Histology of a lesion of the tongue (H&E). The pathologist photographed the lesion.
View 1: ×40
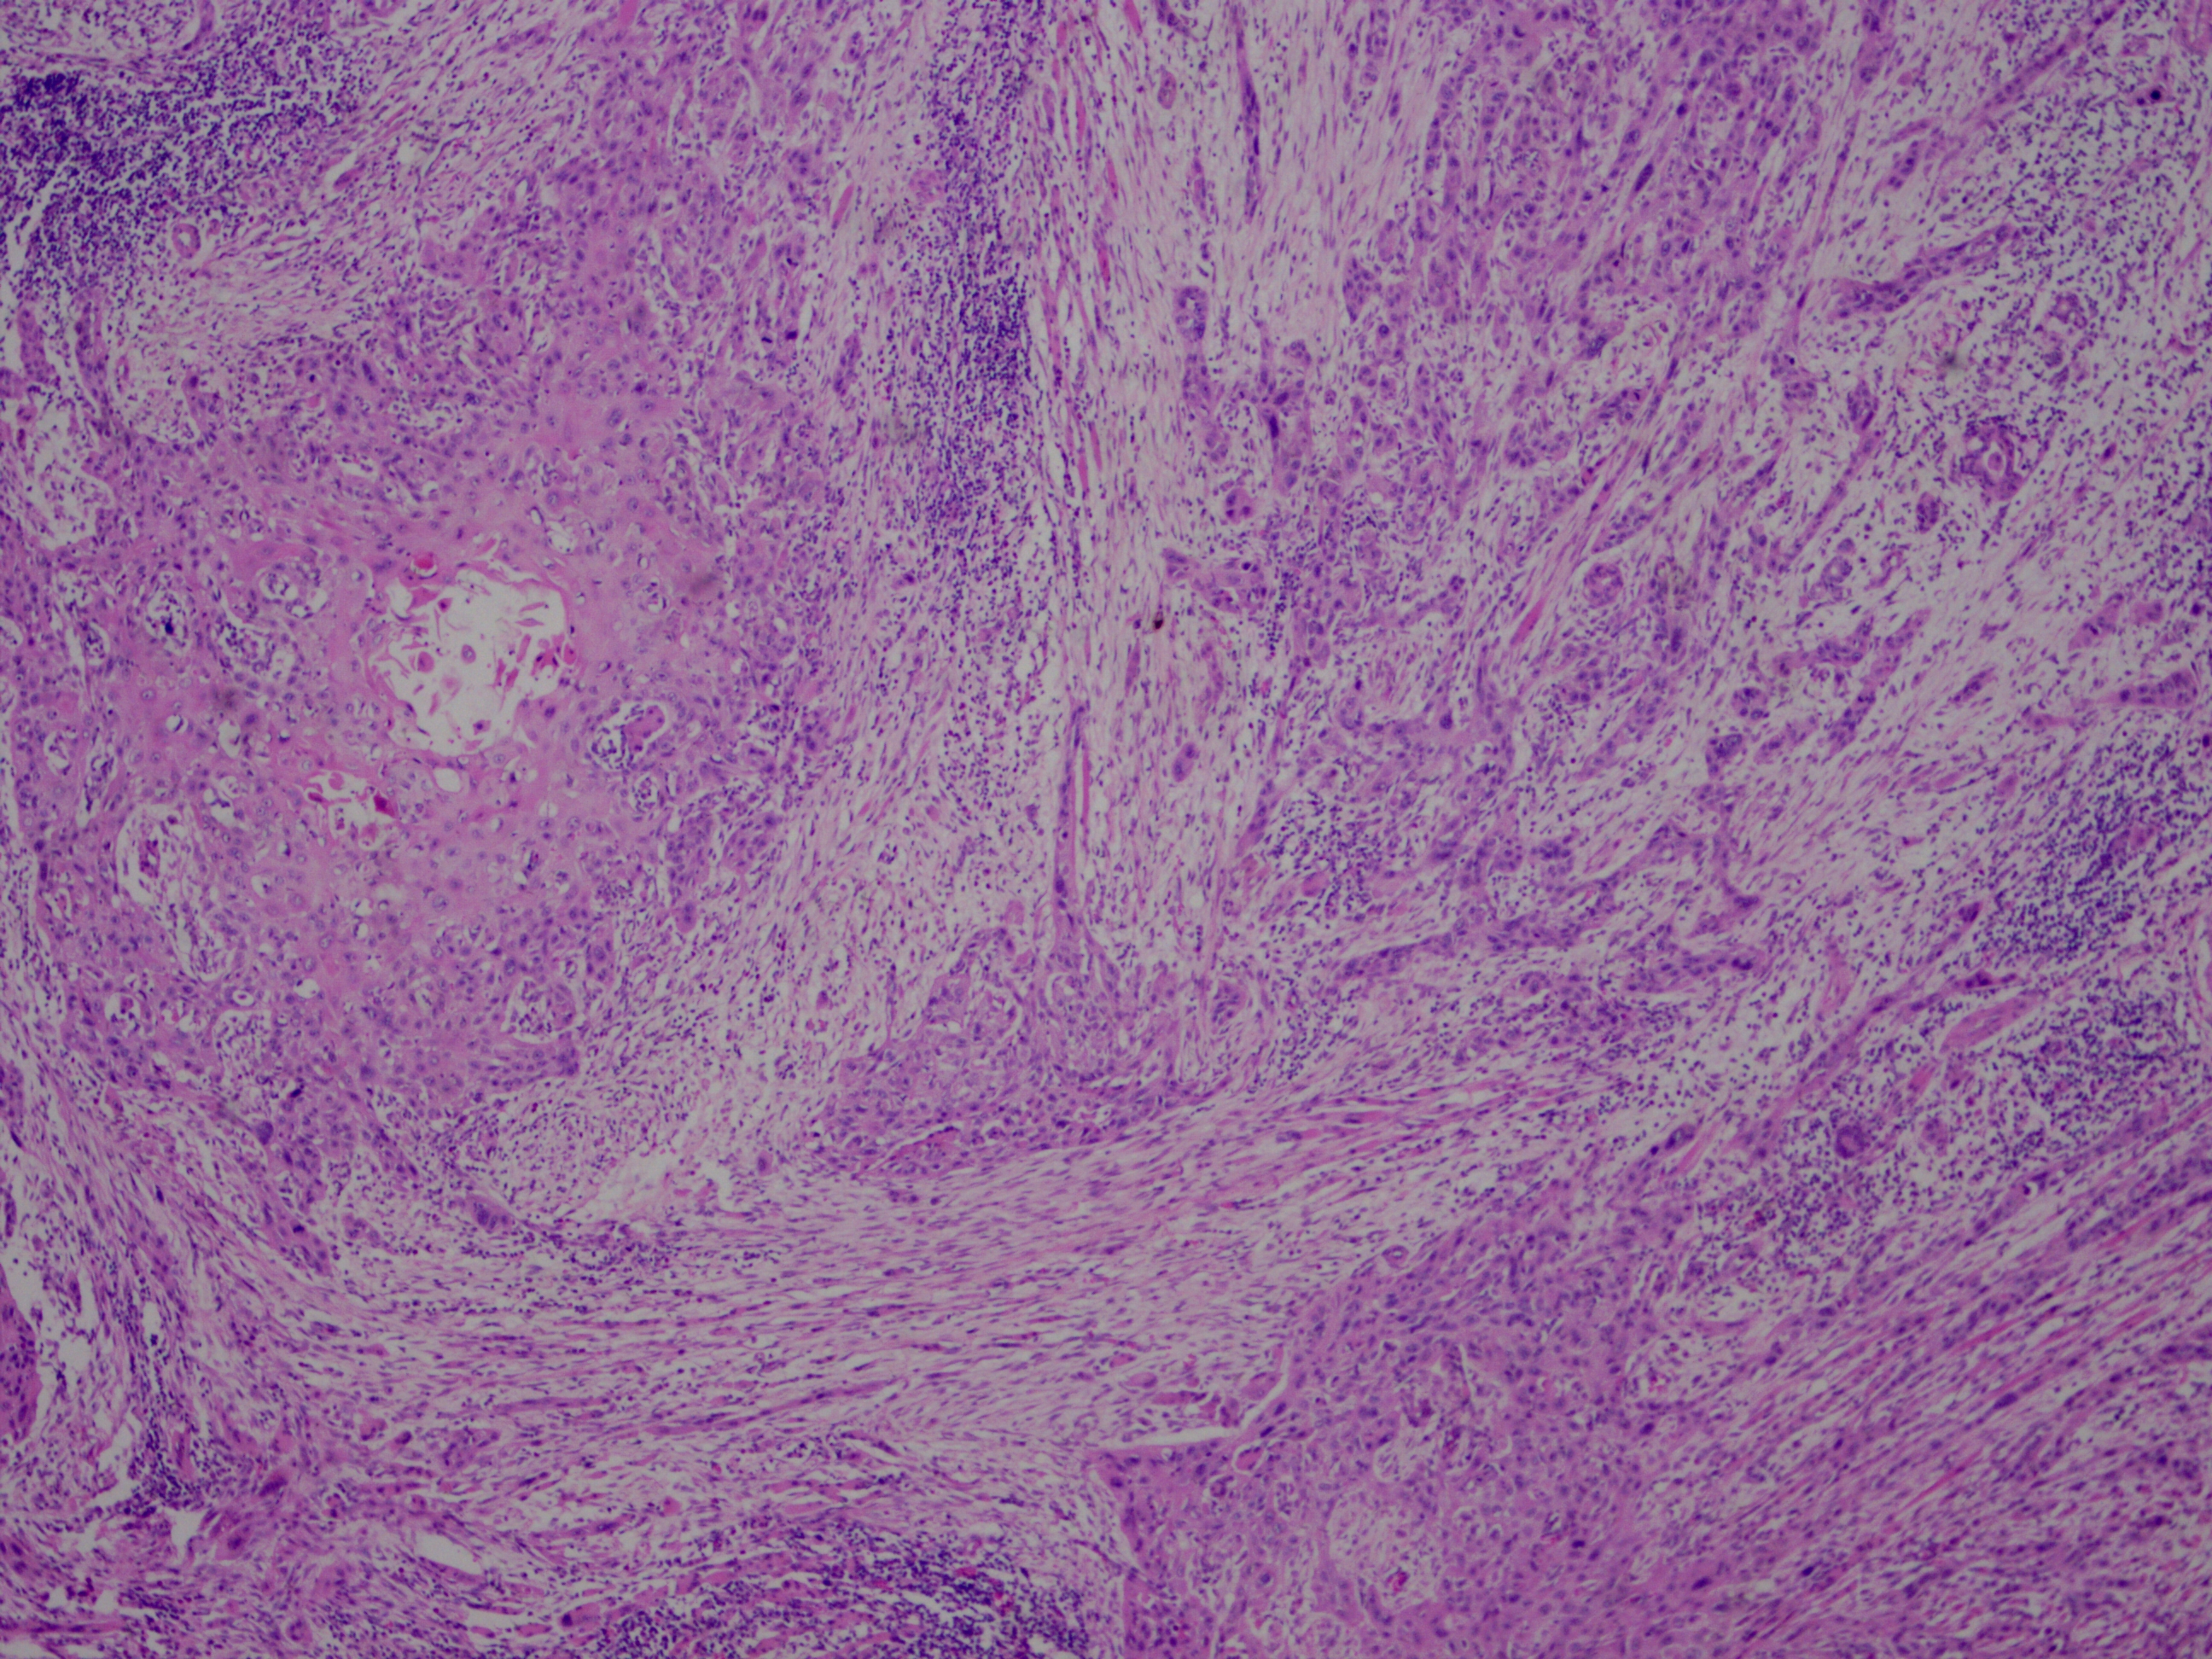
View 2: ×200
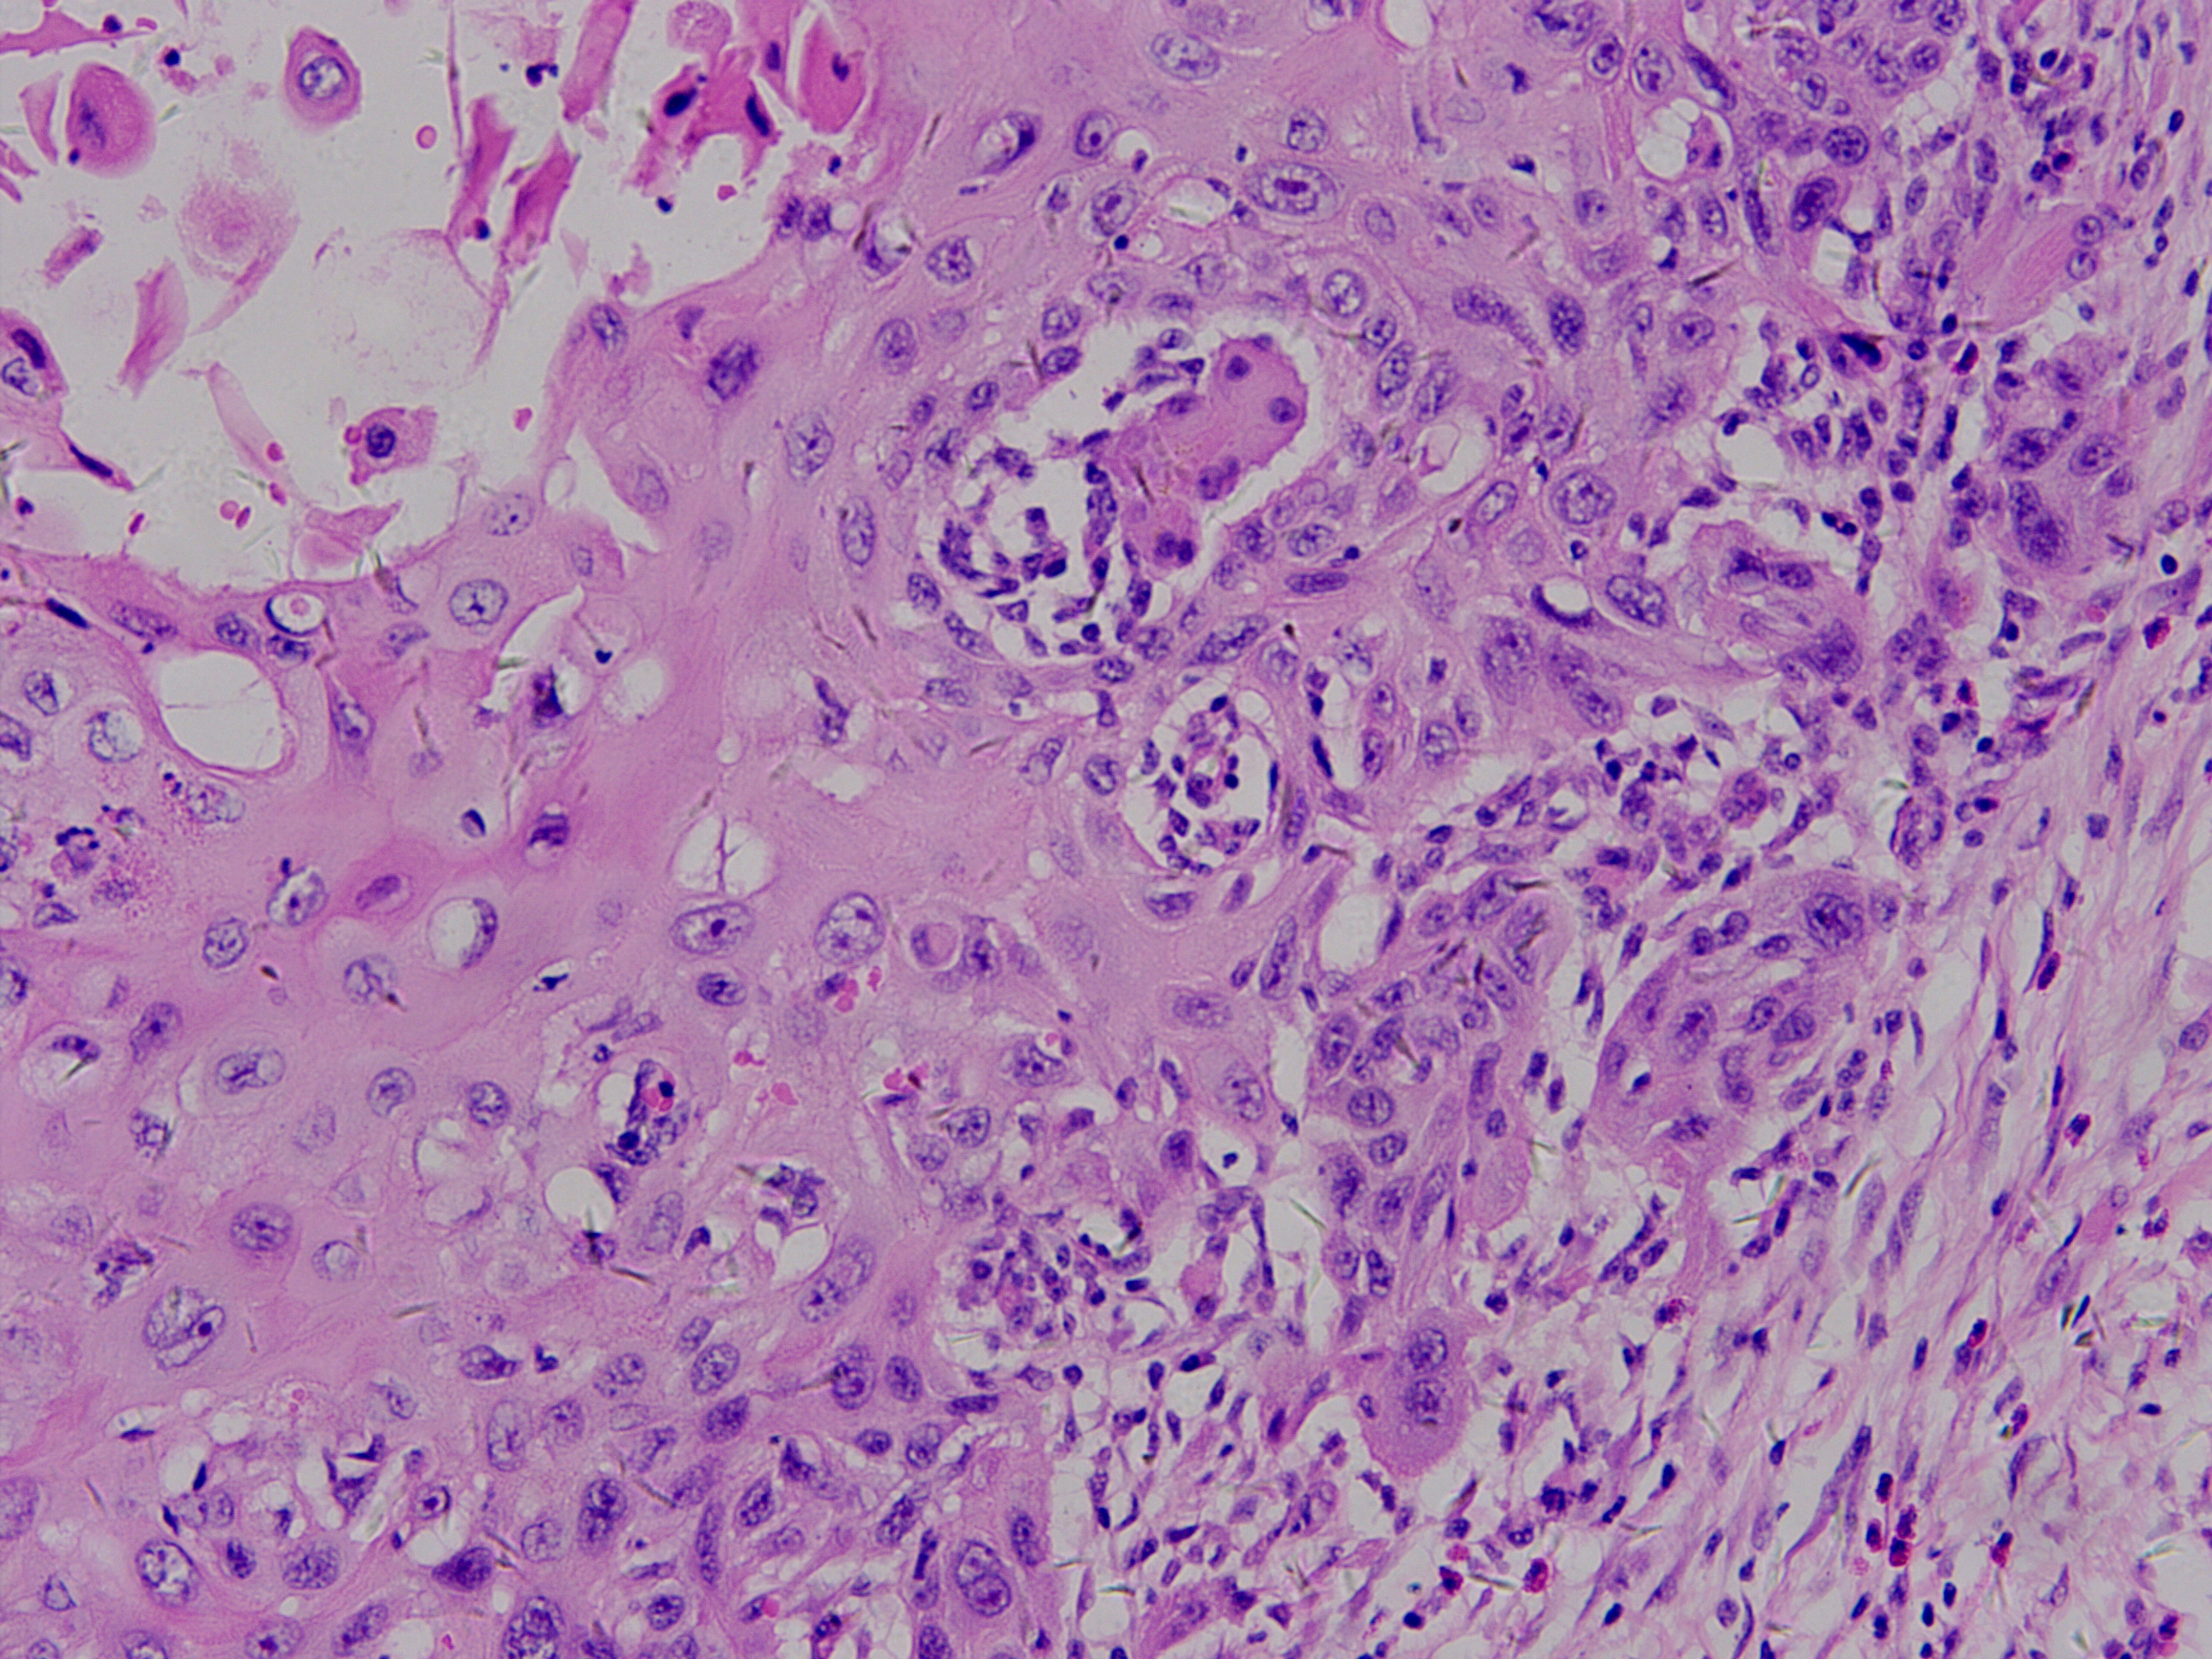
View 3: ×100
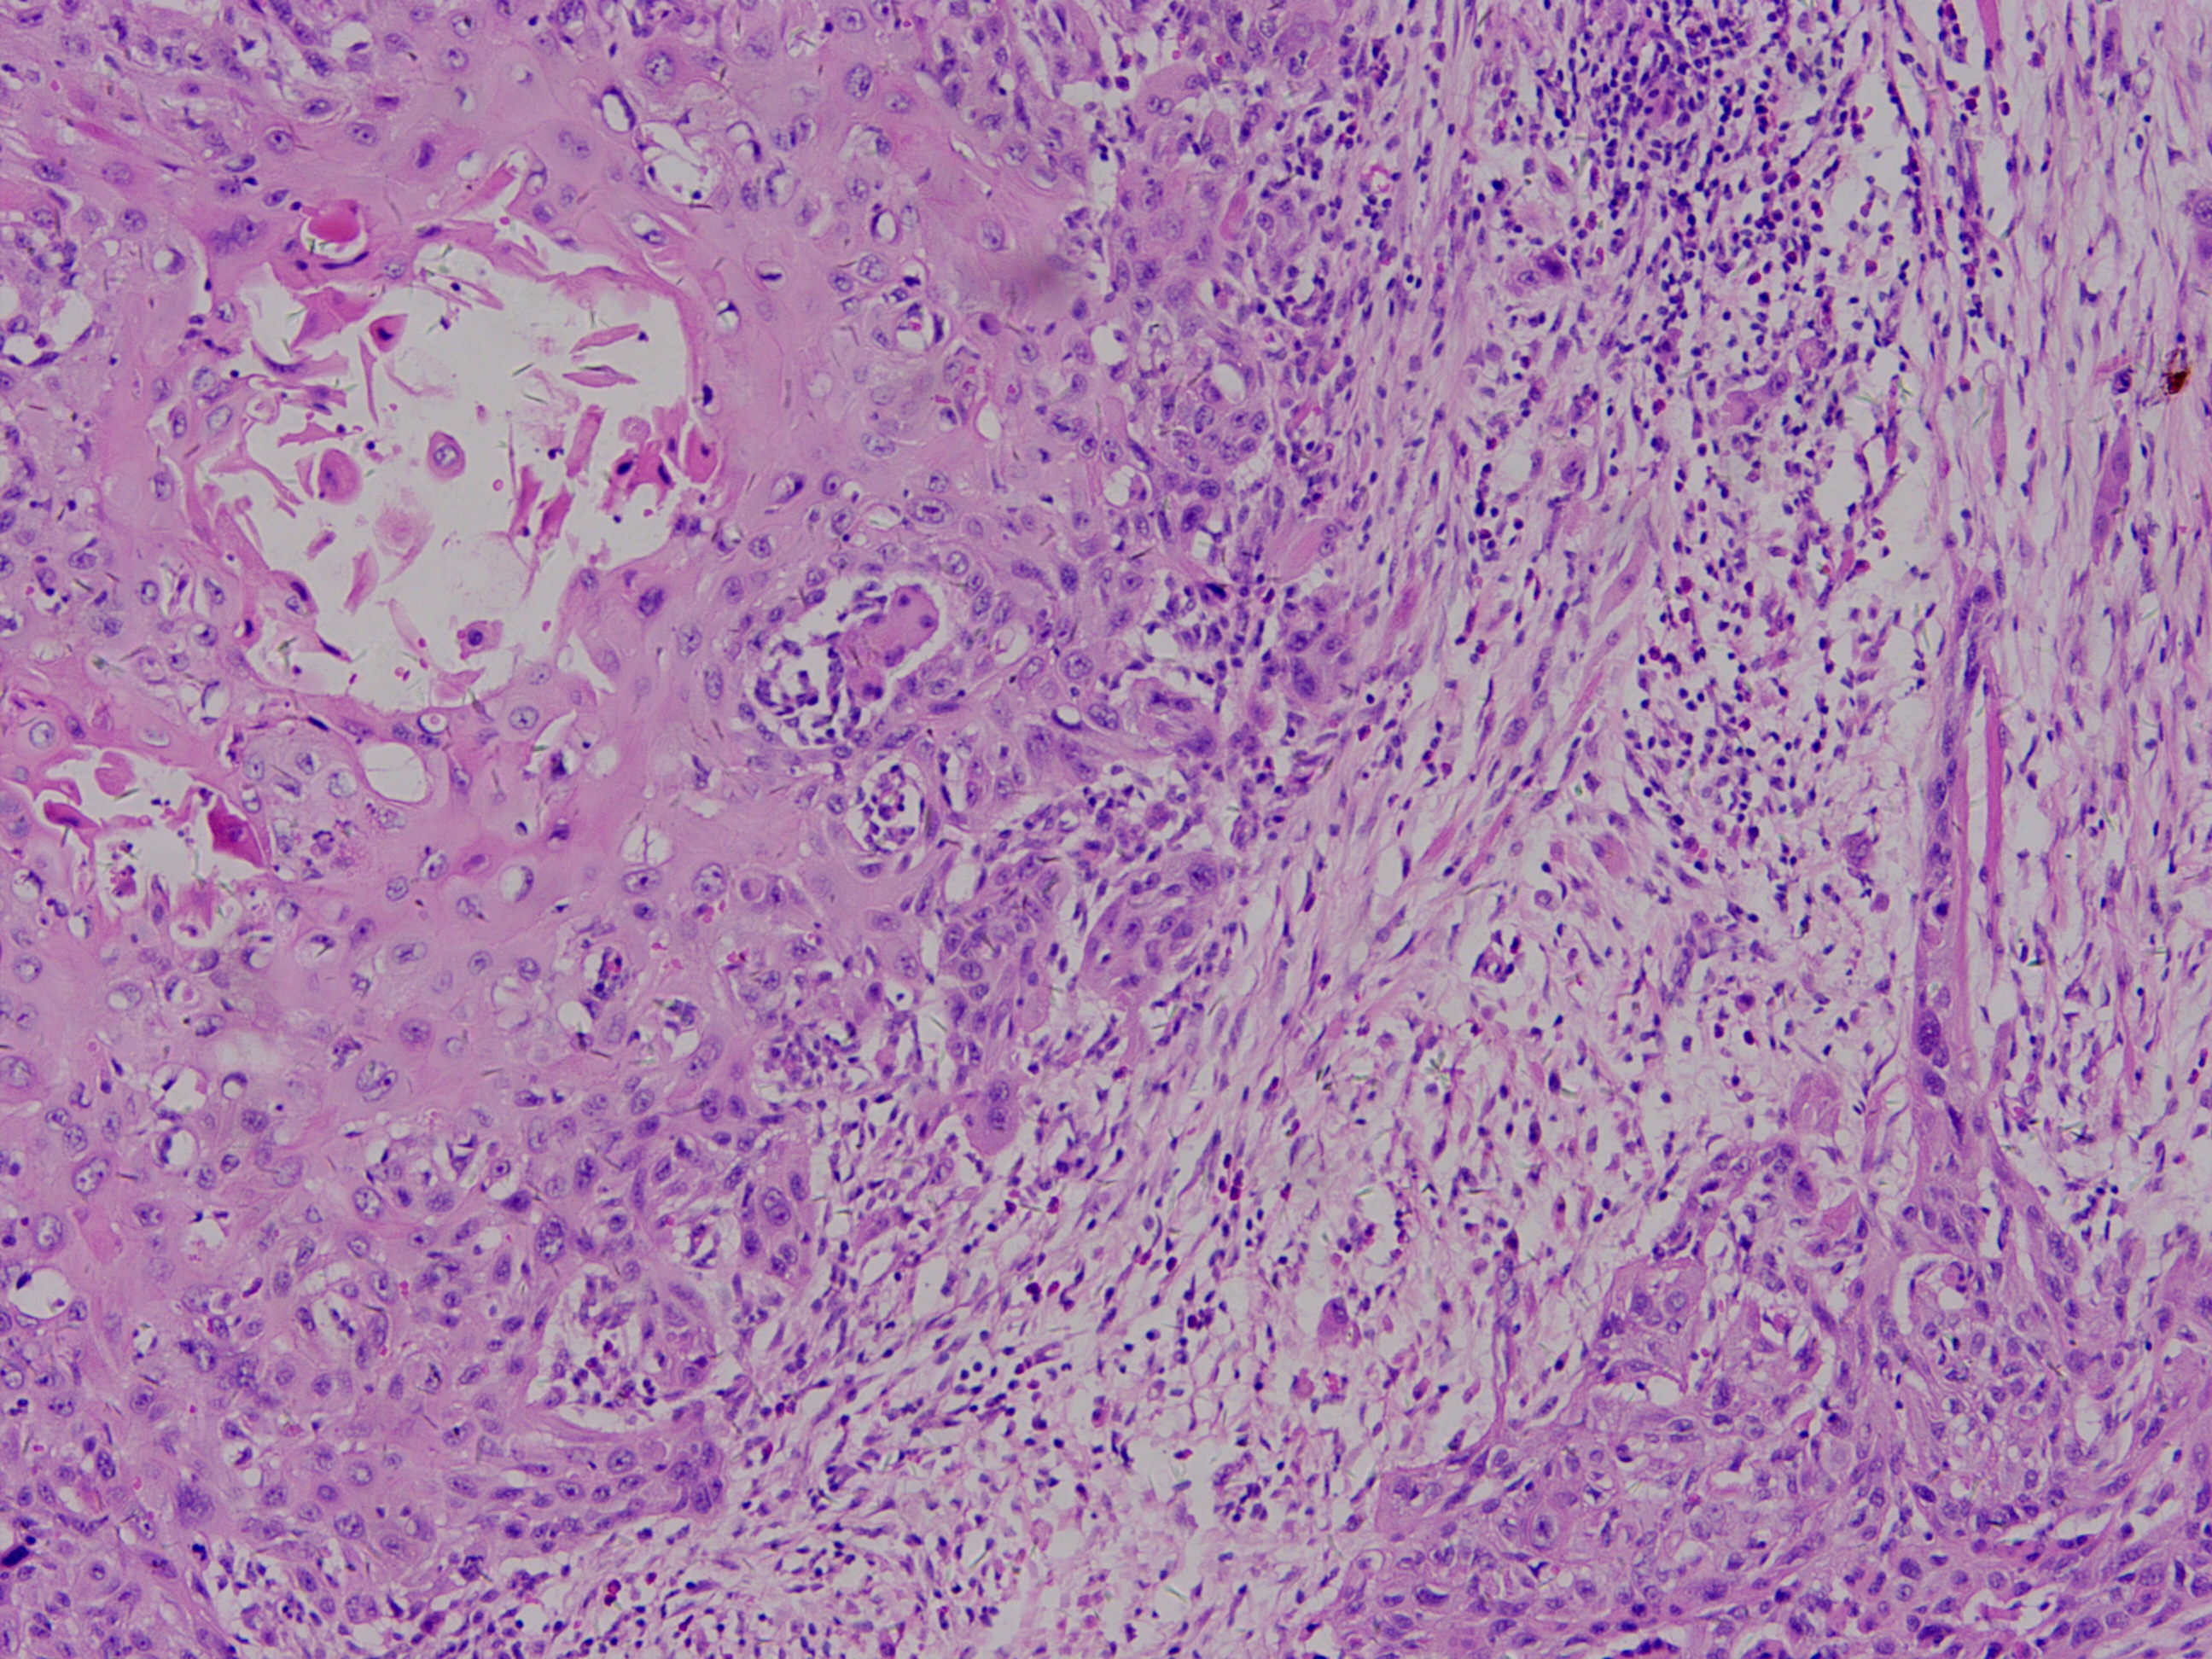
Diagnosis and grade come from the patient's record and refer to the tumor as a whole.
The recorded diagnosis is oral squamous cell carcinoma, moderately differentiated.